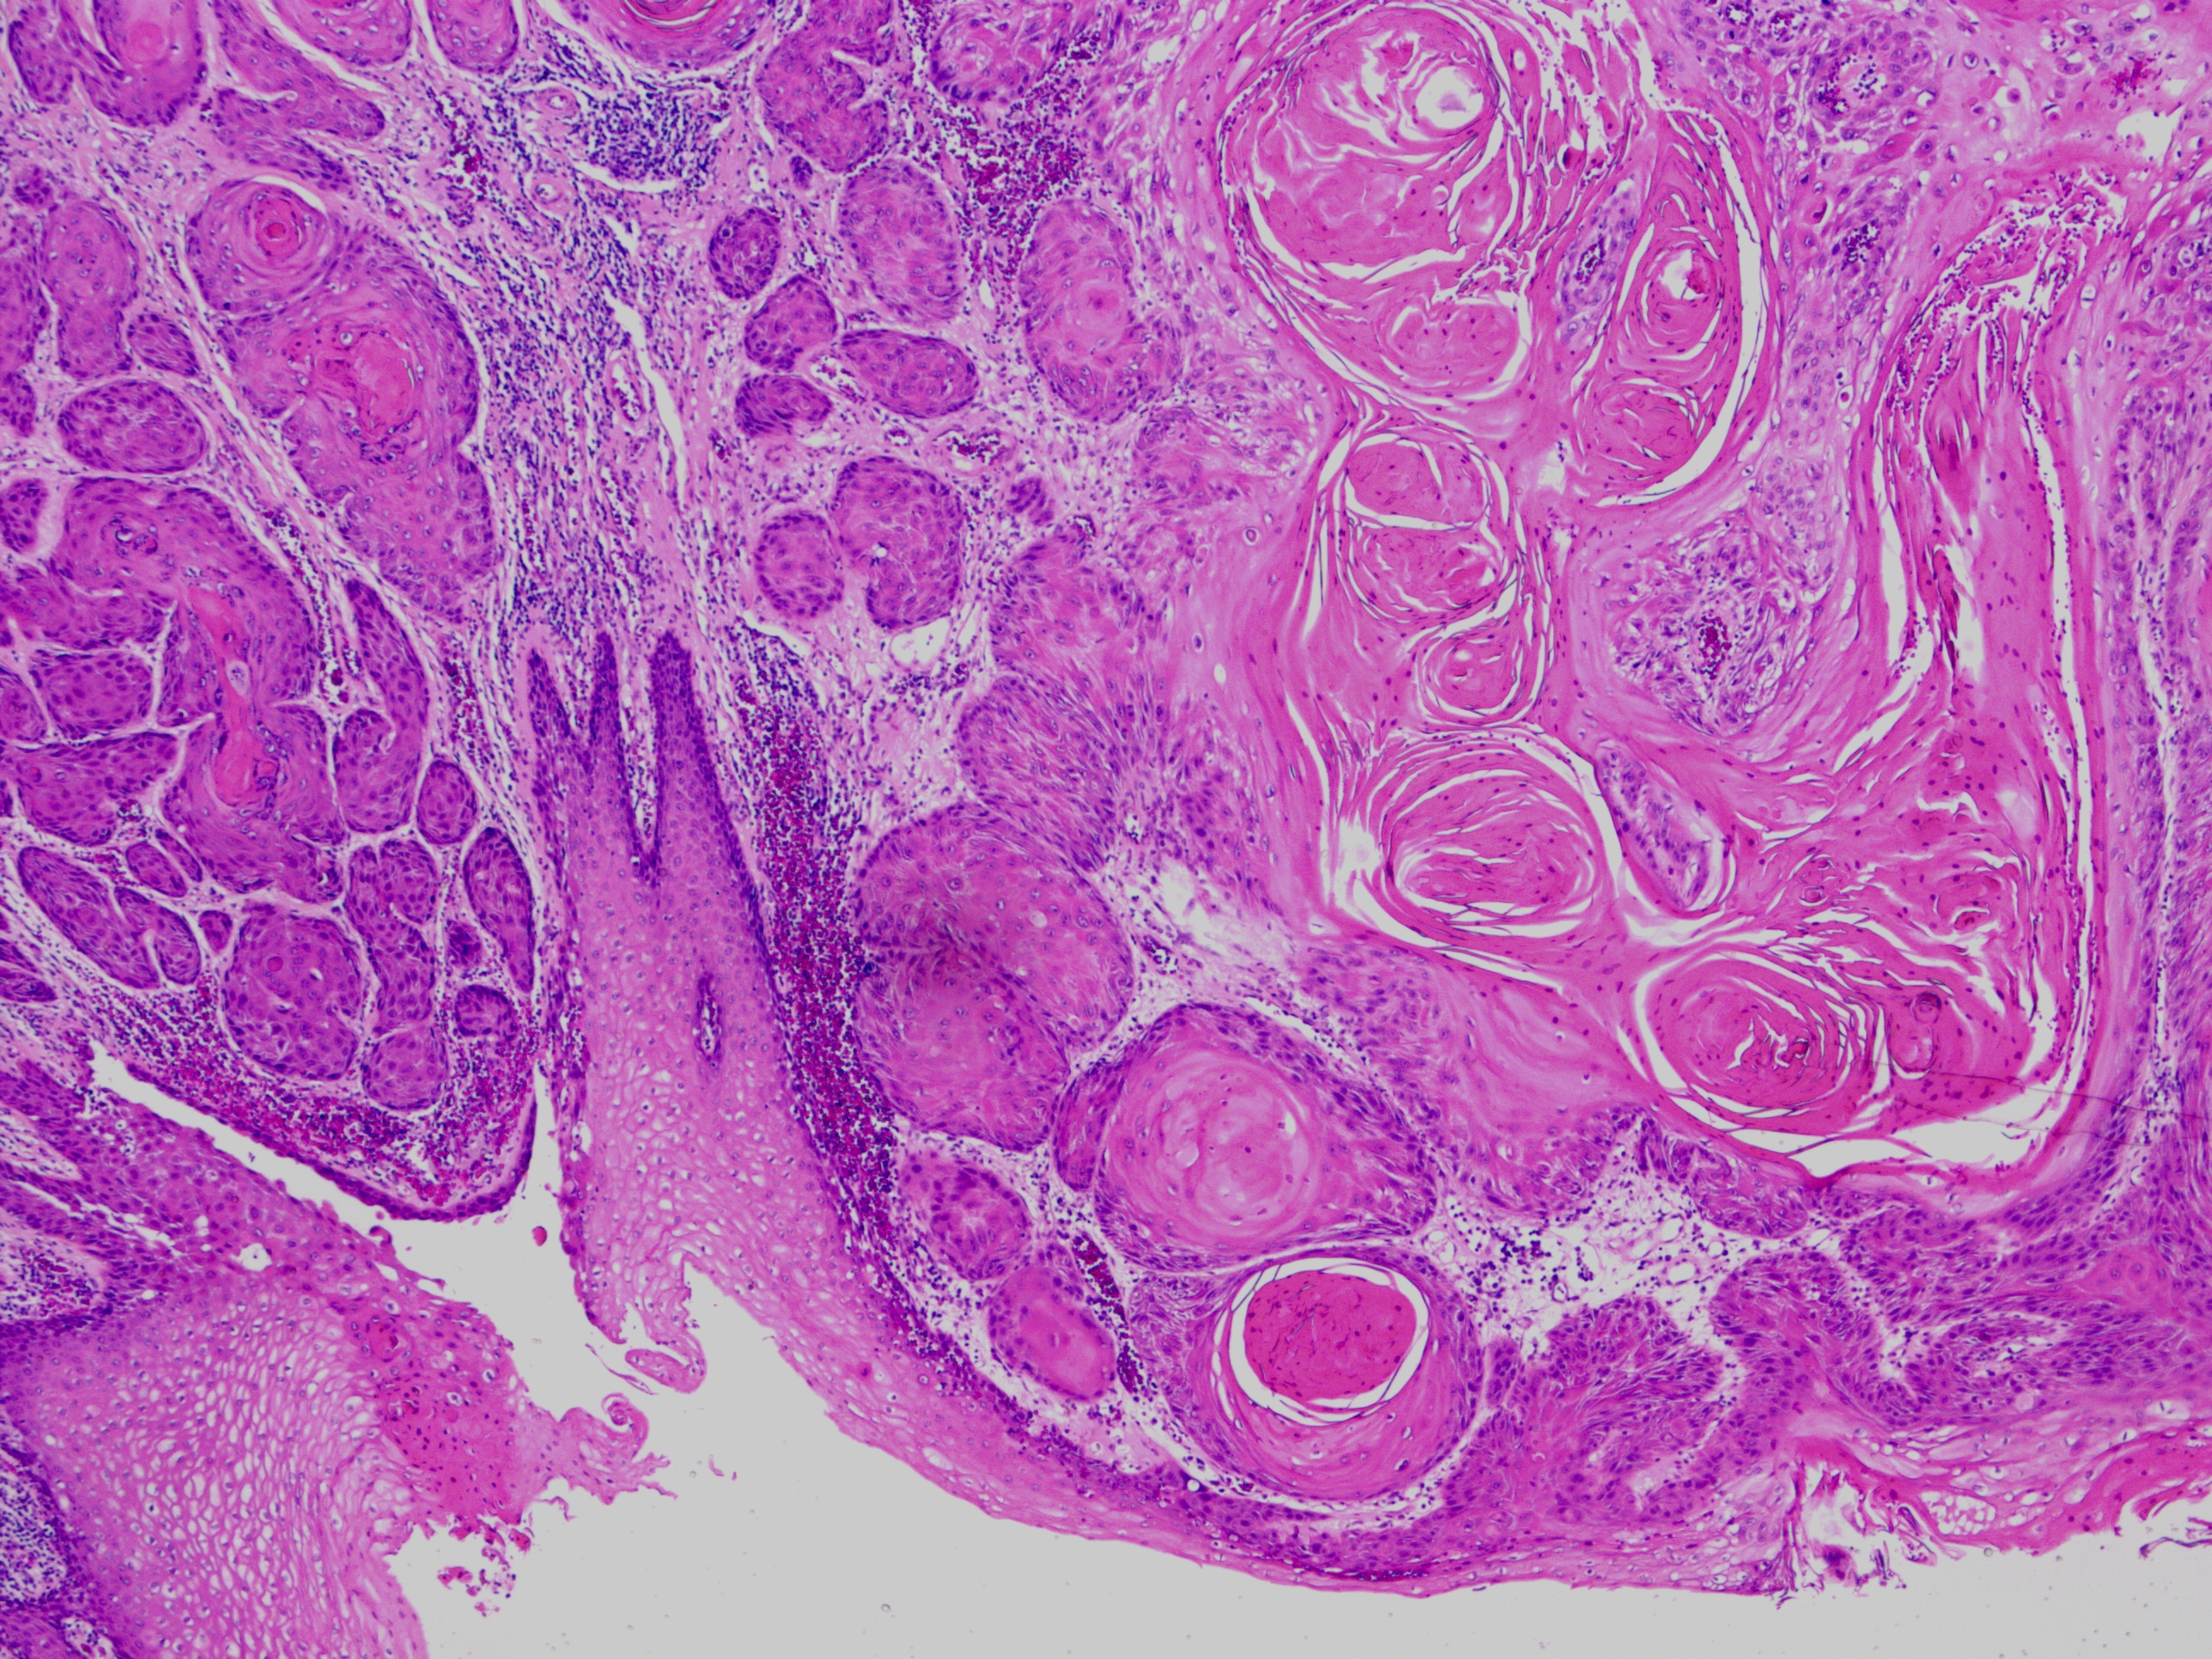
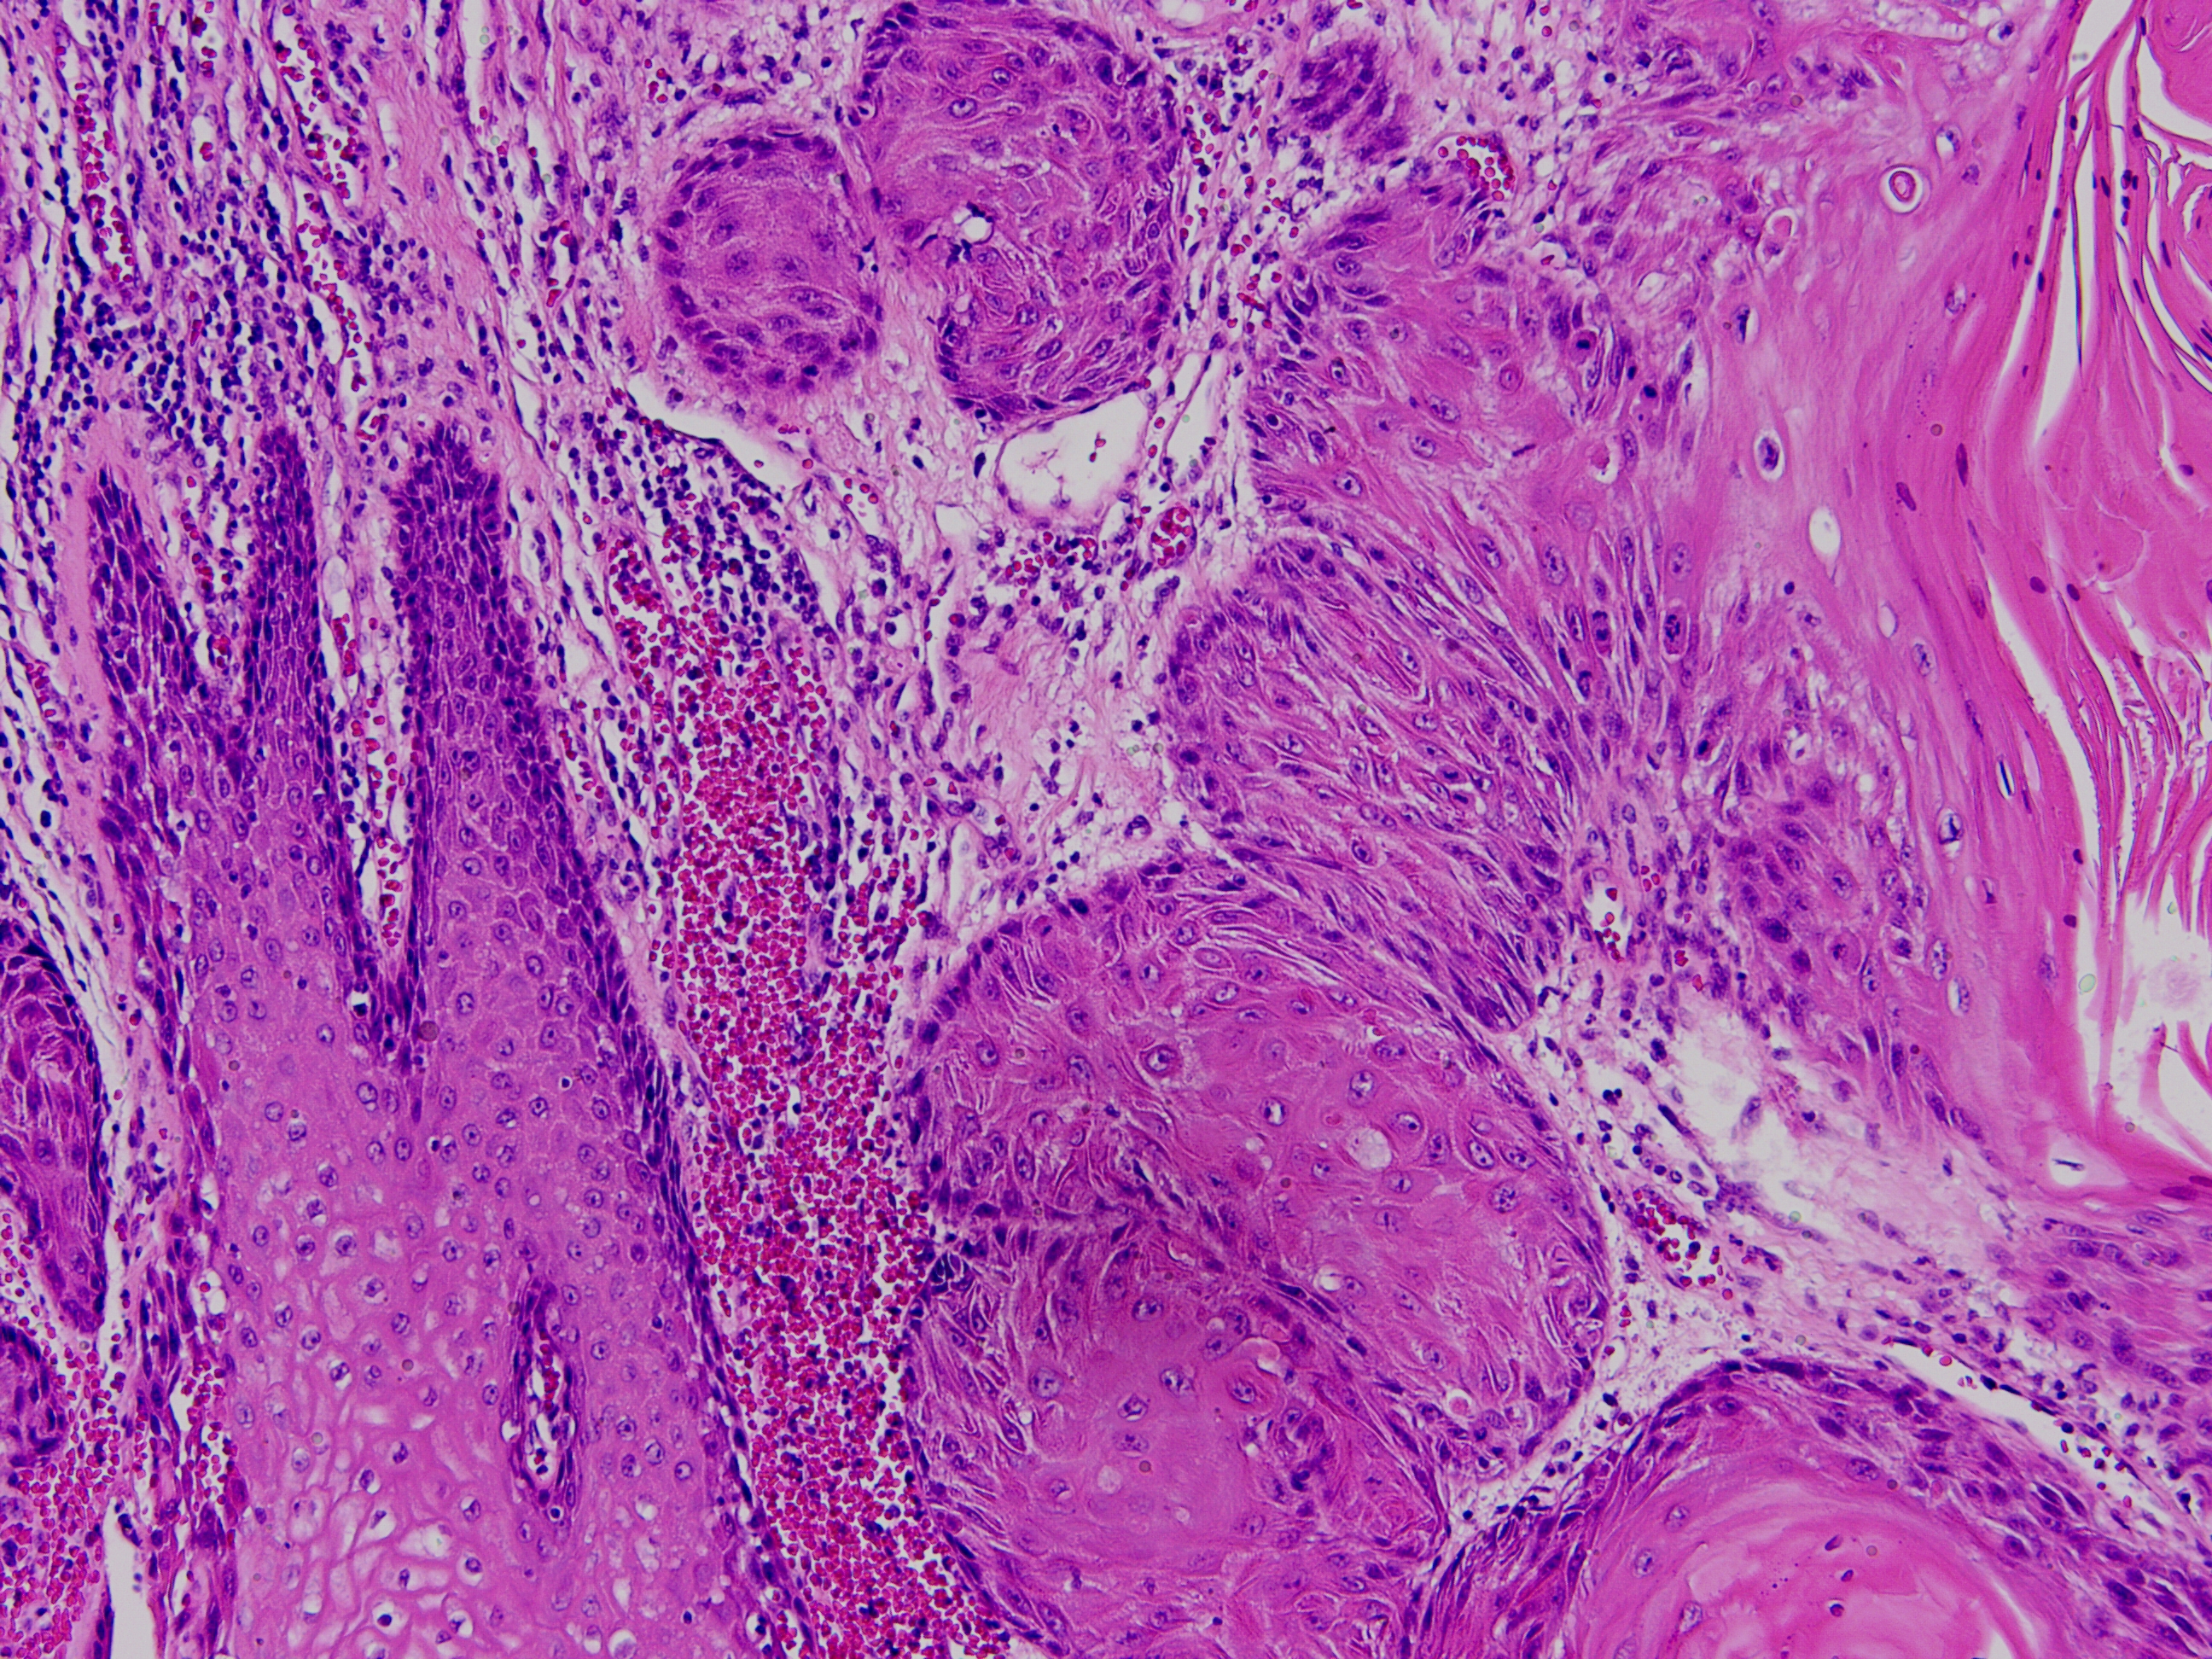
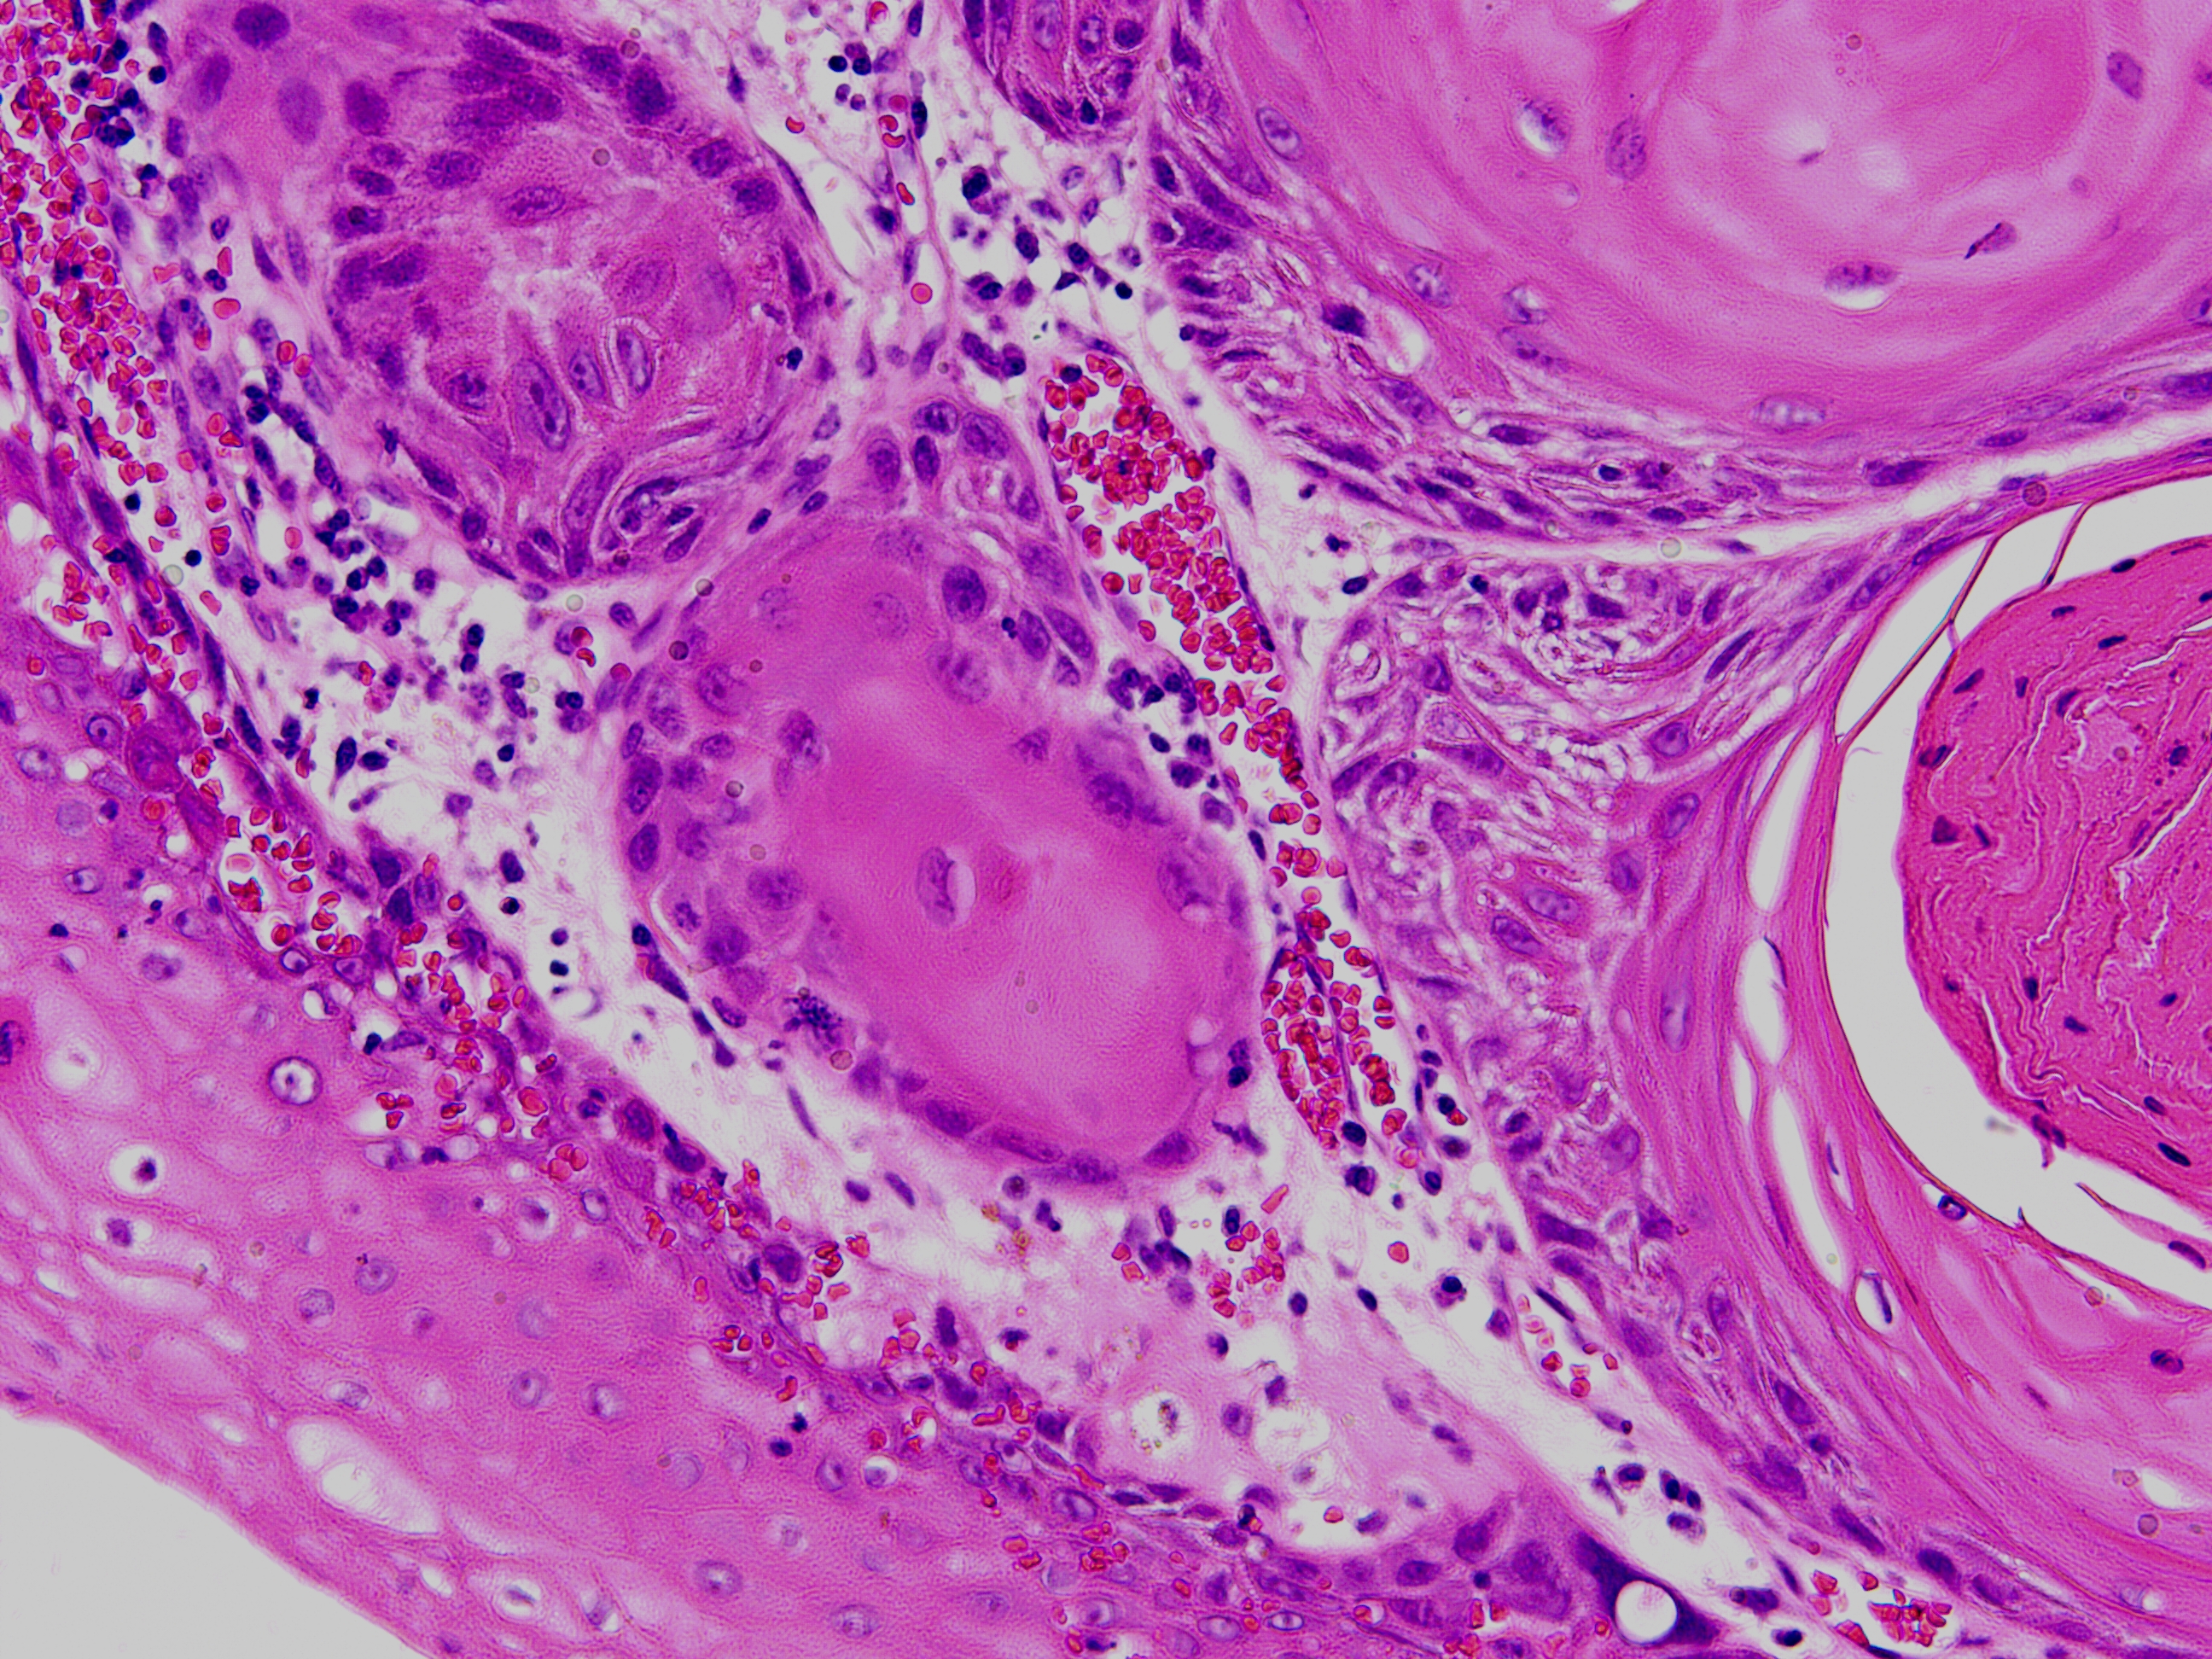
Light microscopy, hematoxylin and eosin stain, tissue from the gingiva or jaw. In view is the tumor using 4x, 10x and 20x objectives, in that order.
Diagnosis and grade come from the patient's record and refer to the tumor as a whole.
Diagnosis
Squamous cell carcinoma, moderately differentiated.